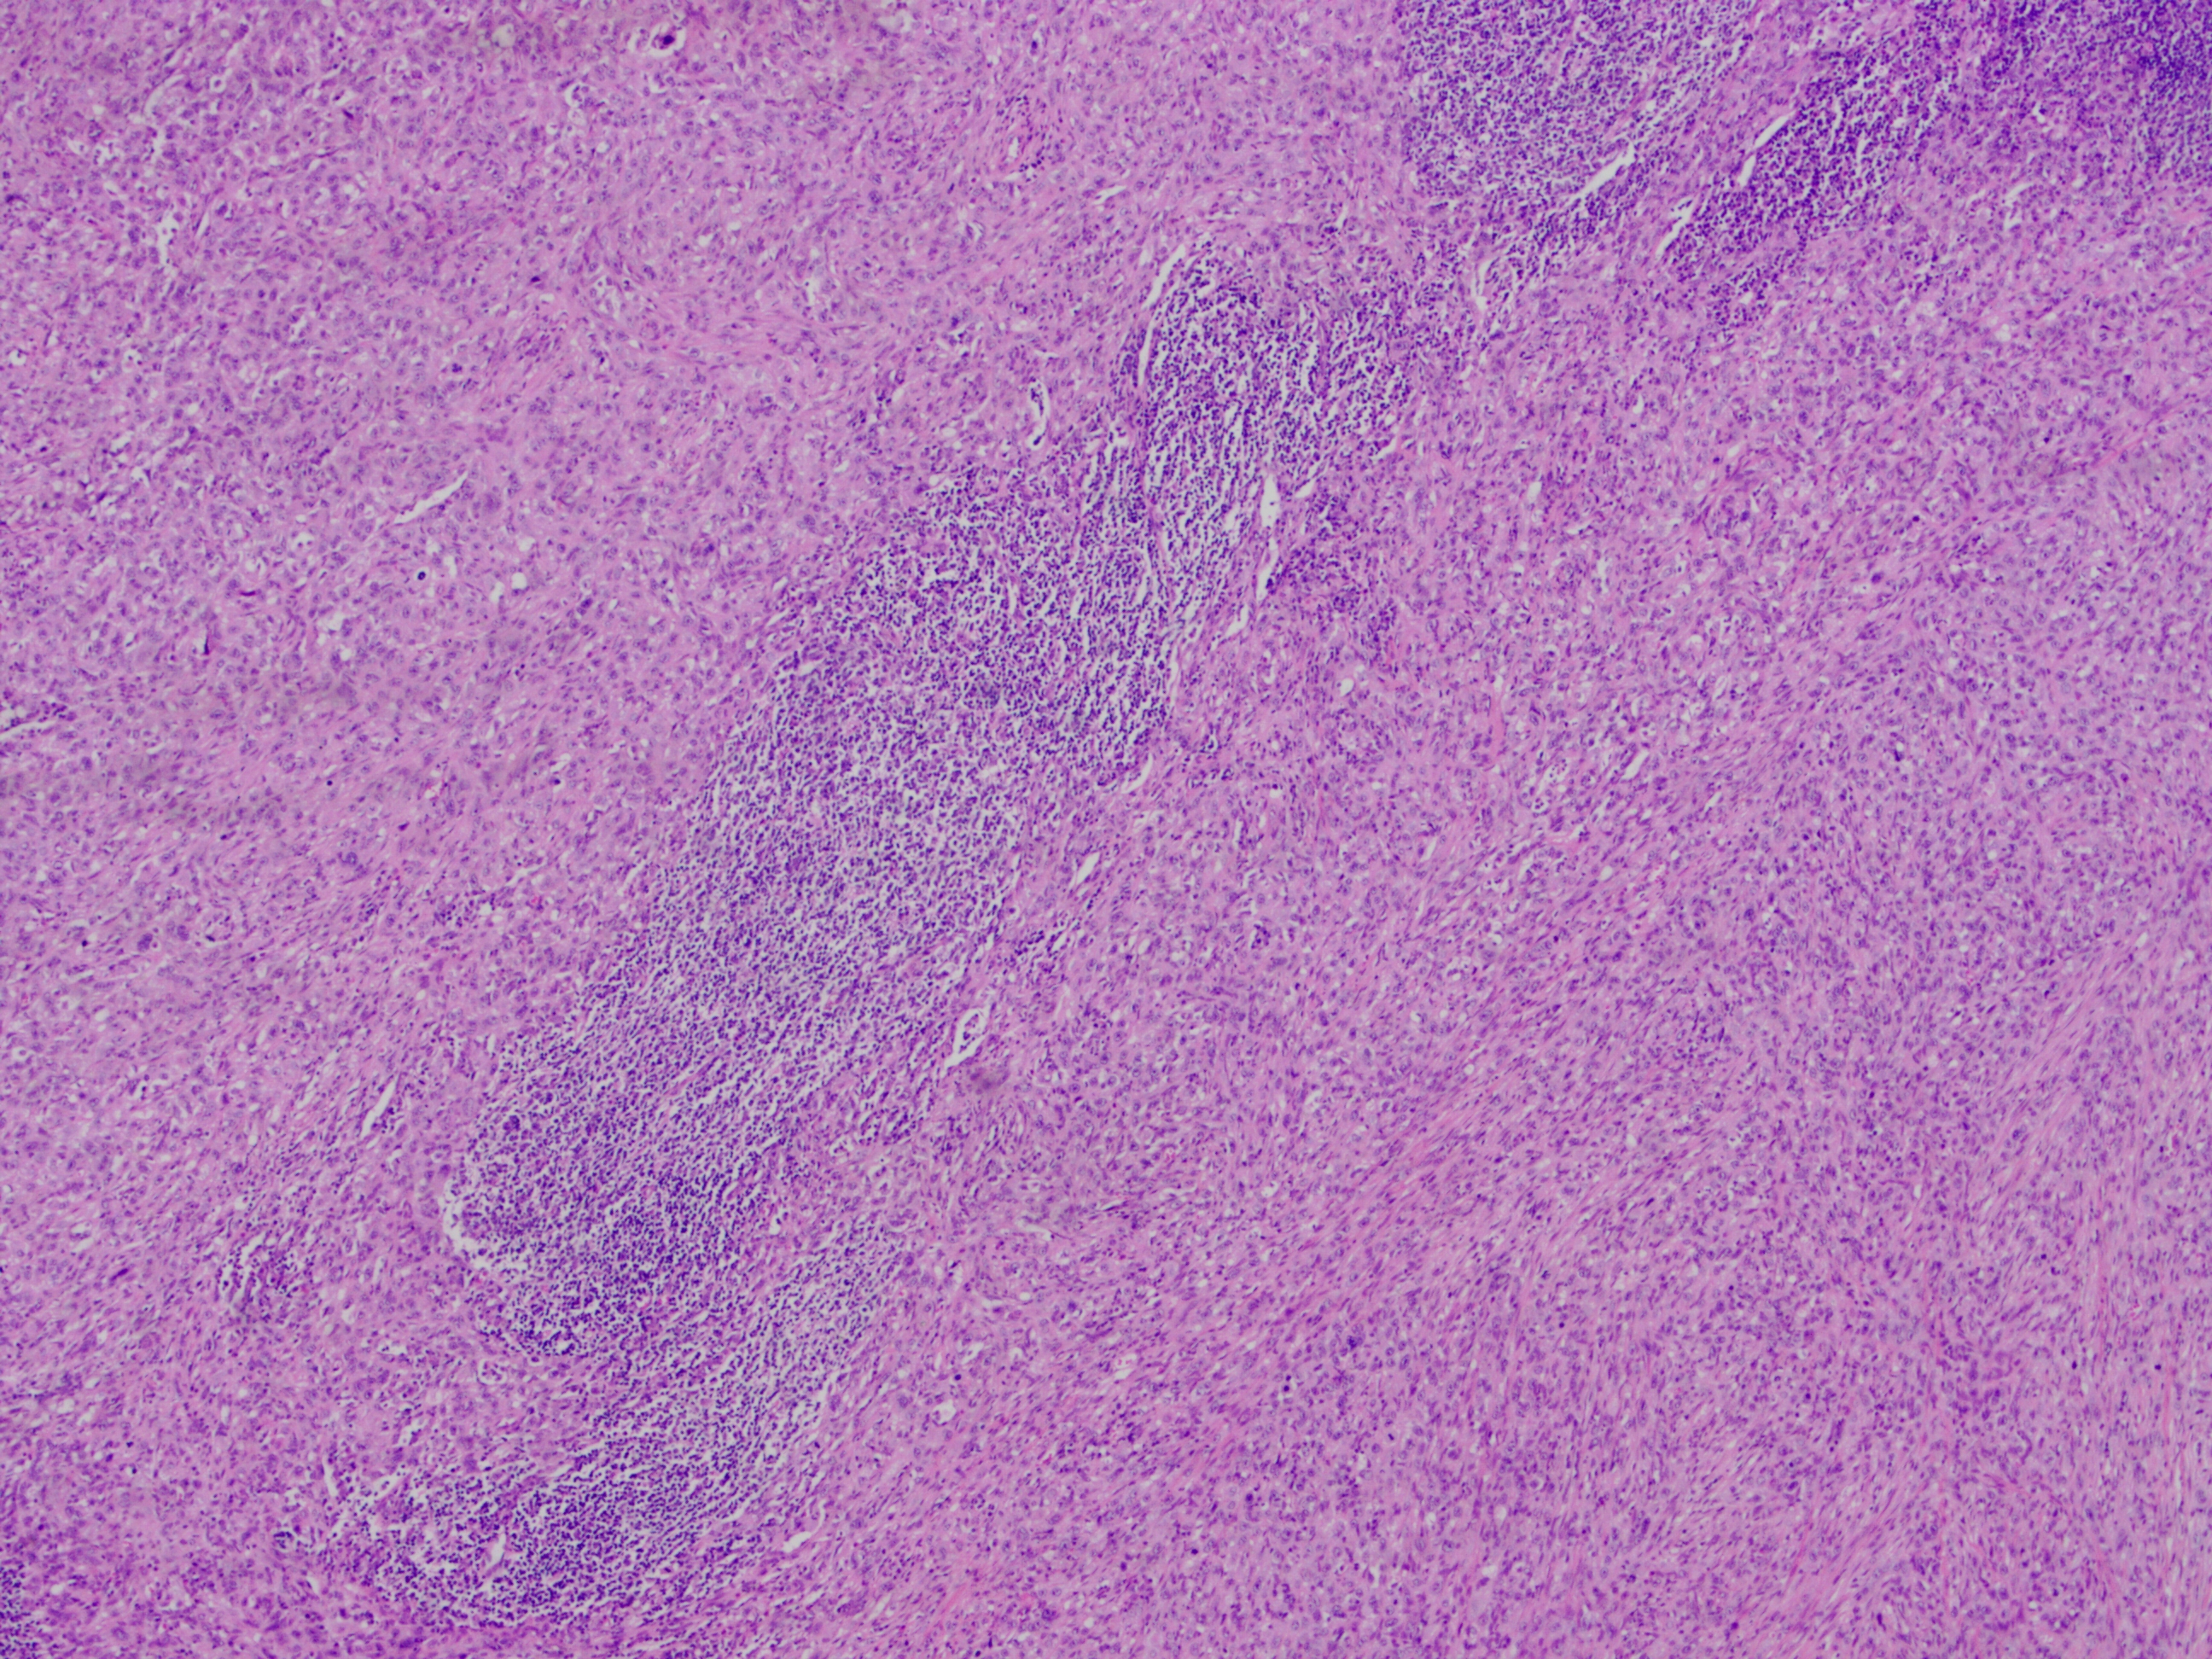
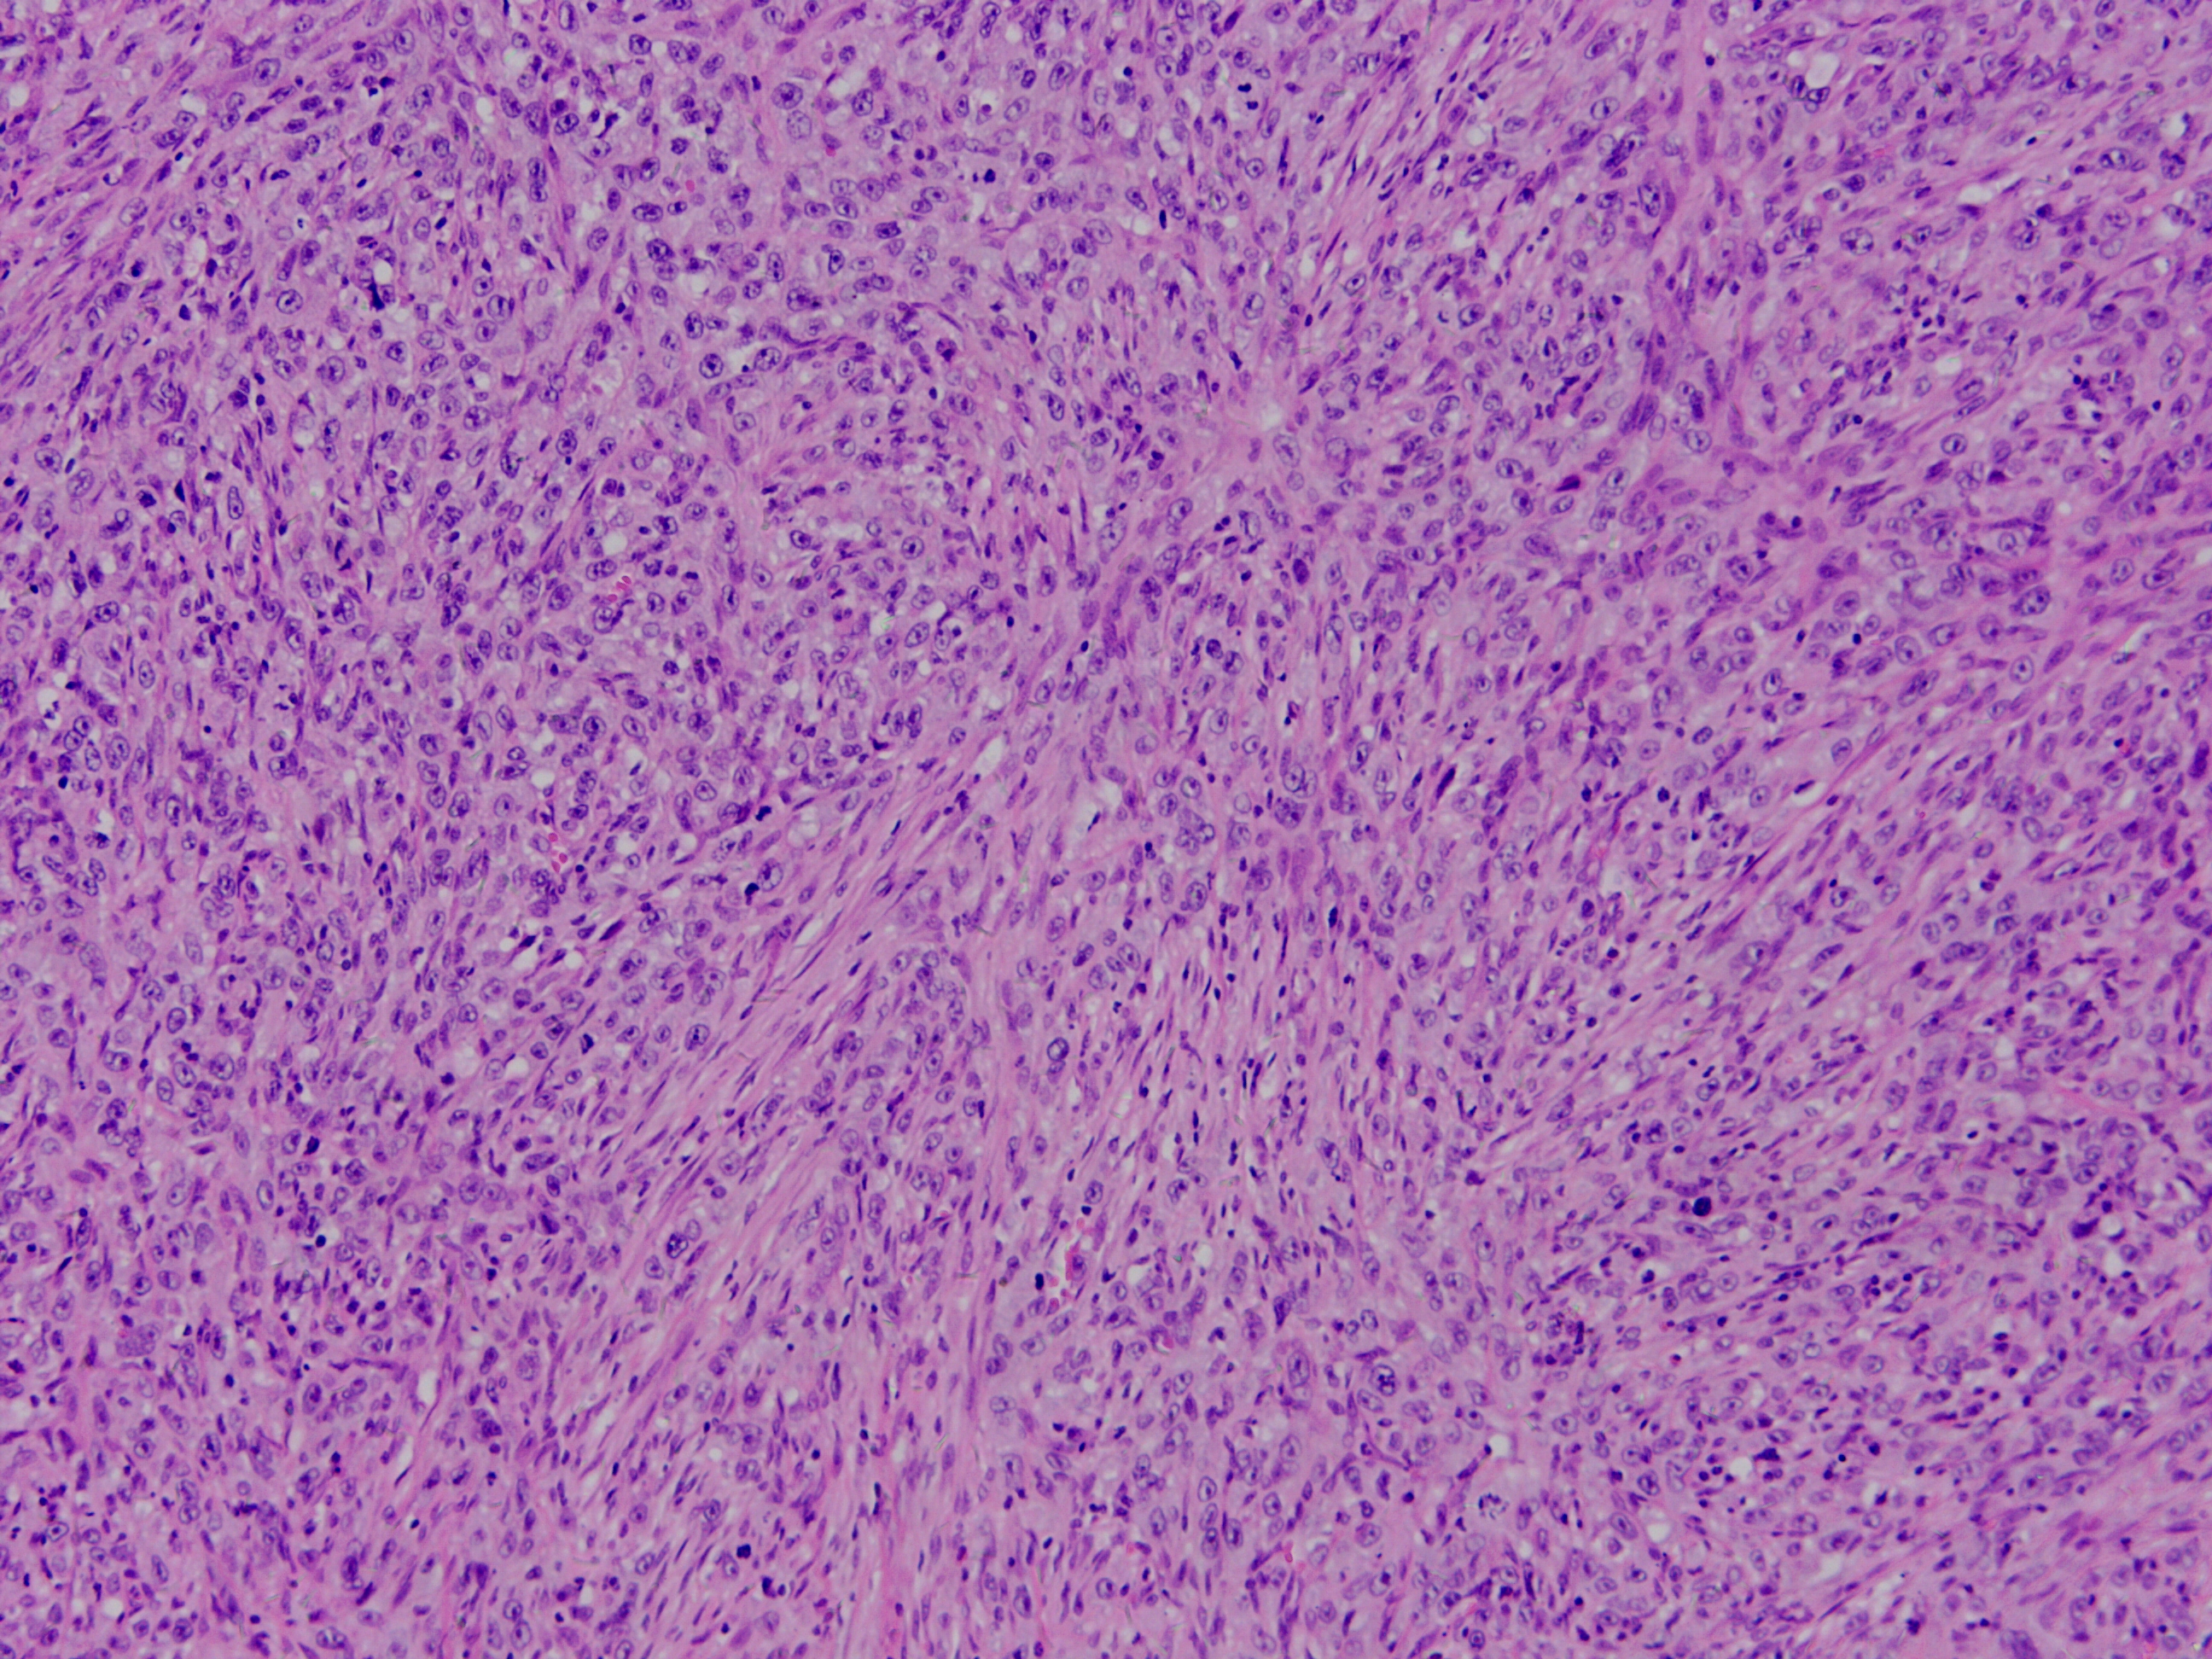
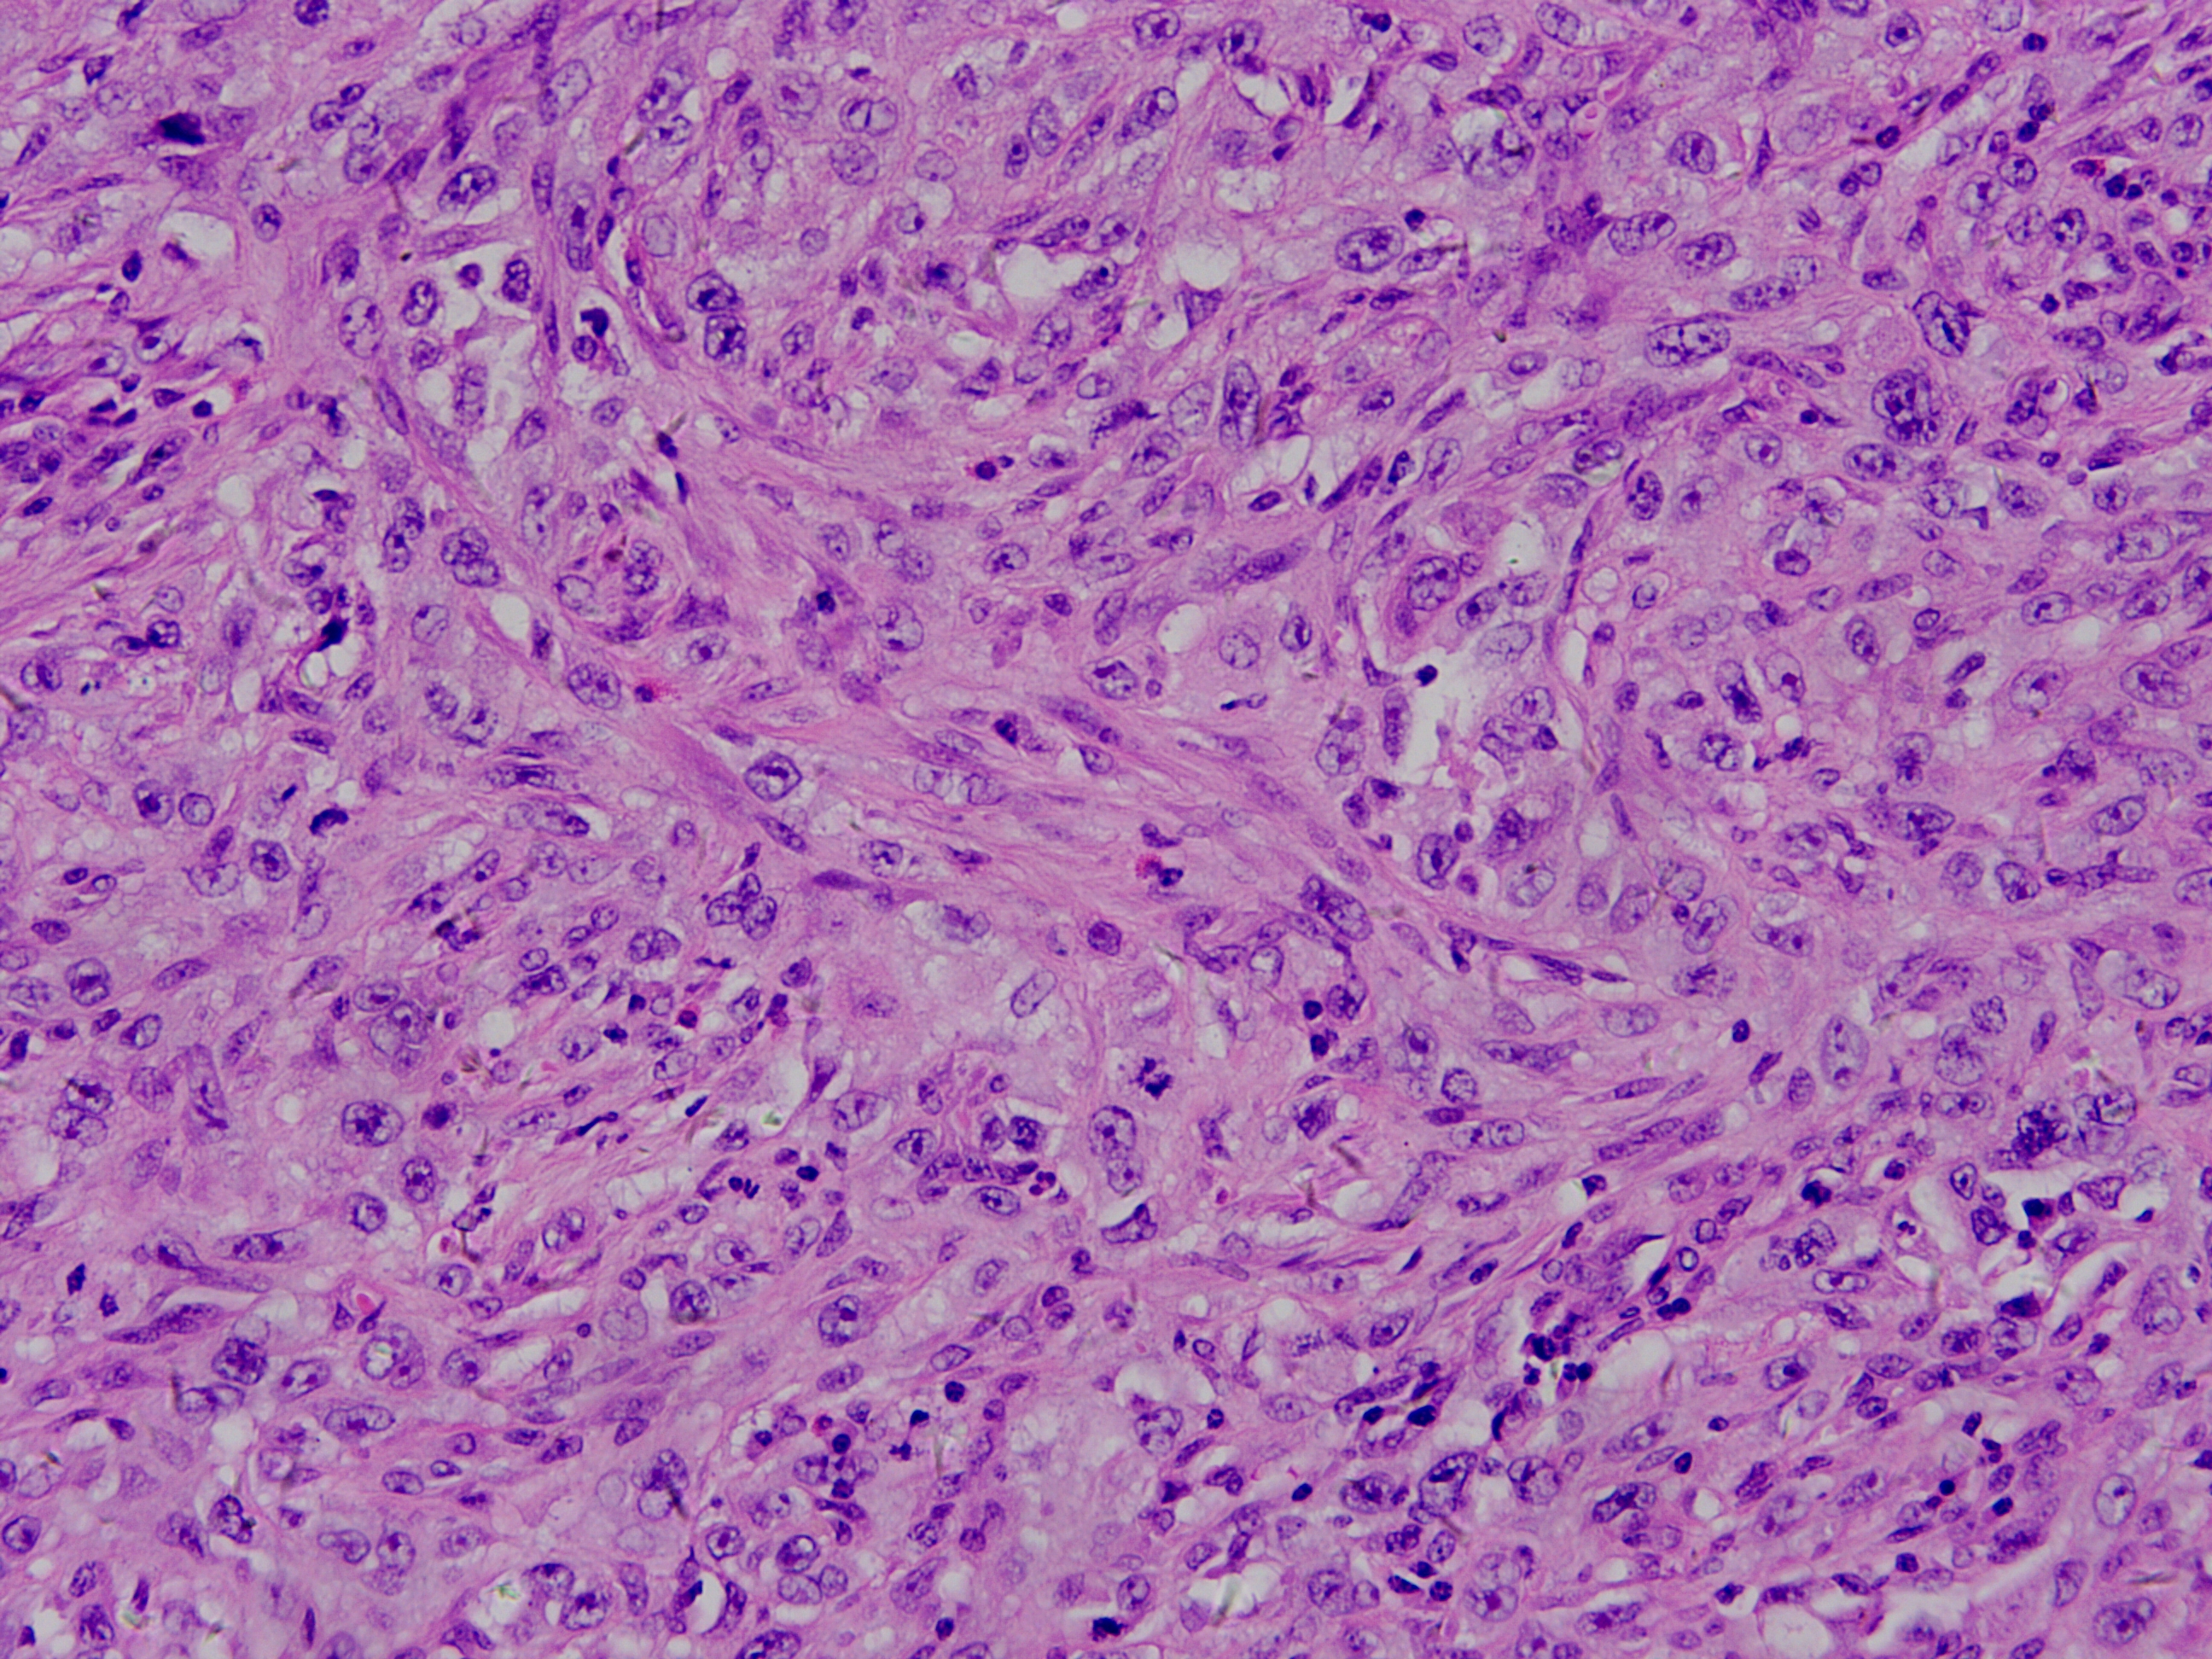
H&E-stained tissue from a patient who had surgery for a lesion of the gingiva or jaw. The photos show the center of the lesion with objectives of 4×, 10× and 20×, in that order.
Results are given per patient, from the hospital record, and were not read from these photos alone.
The recorded diagnosis is moderately differentiated oral squamous cell carcinoma. The patient's record lists regional lymph node metastasis. No evidence of perineural invasion or intravascular tumor emboli is recorded. The resection margin was clear of tumor.